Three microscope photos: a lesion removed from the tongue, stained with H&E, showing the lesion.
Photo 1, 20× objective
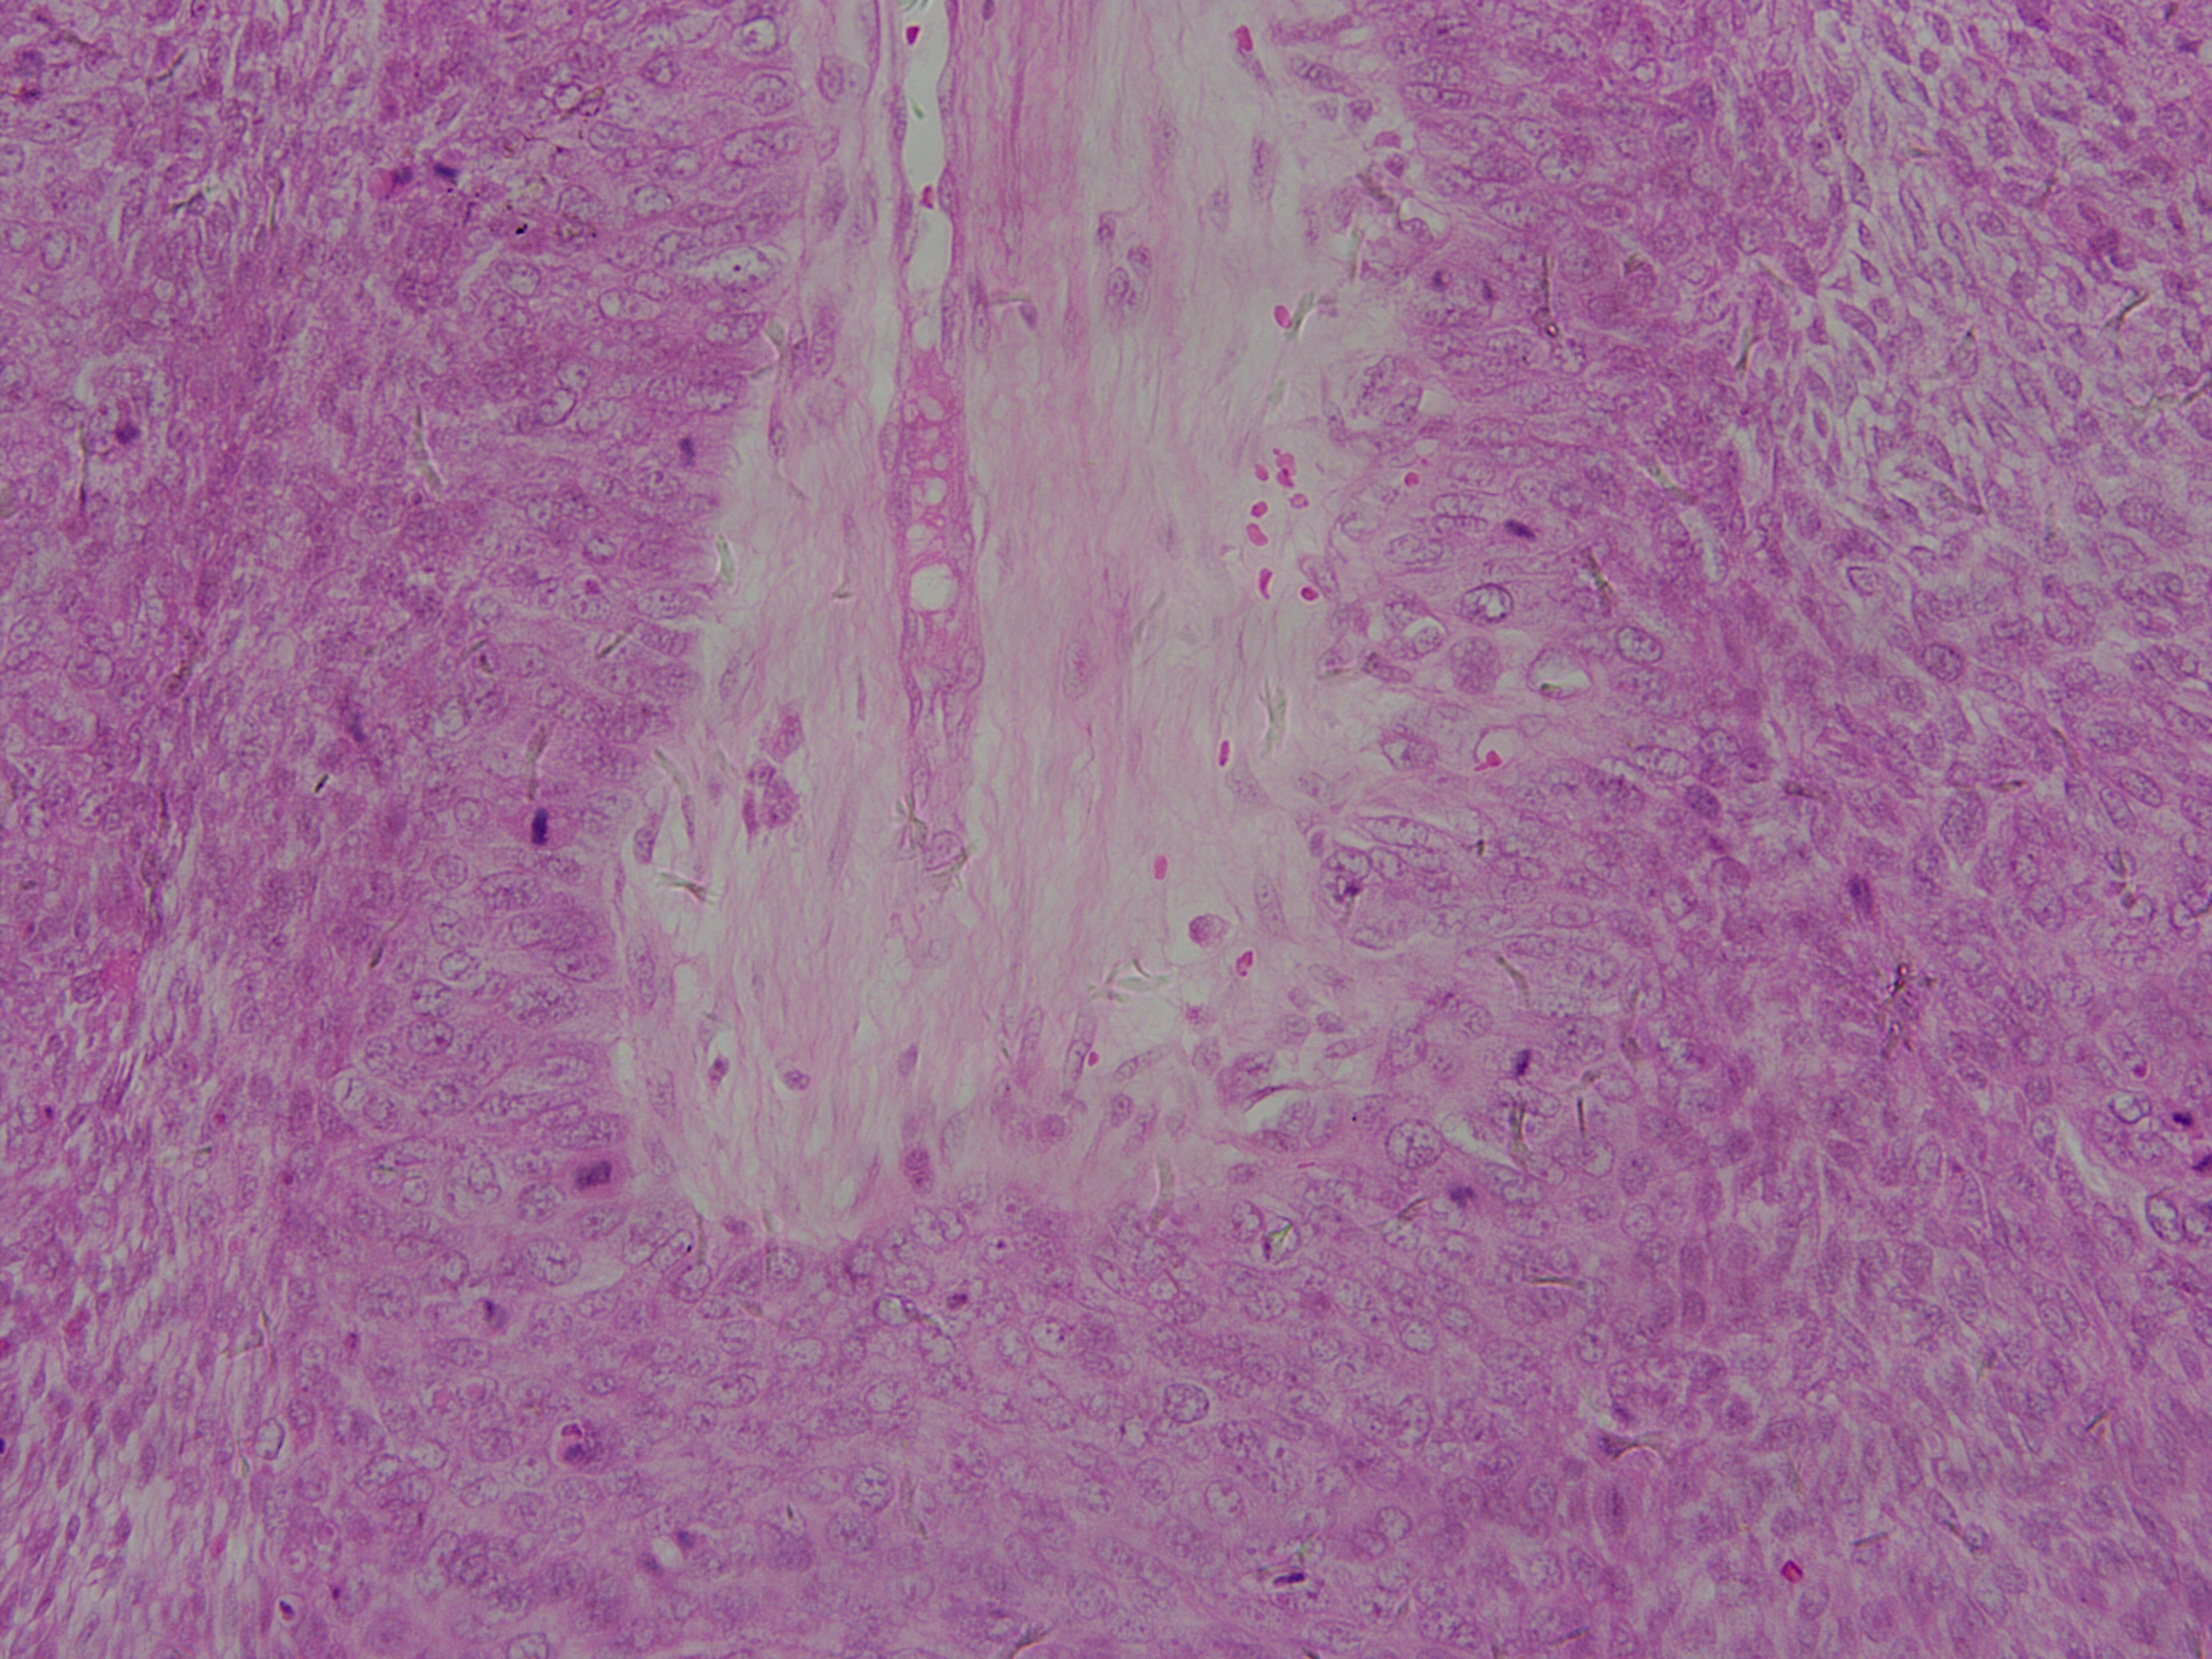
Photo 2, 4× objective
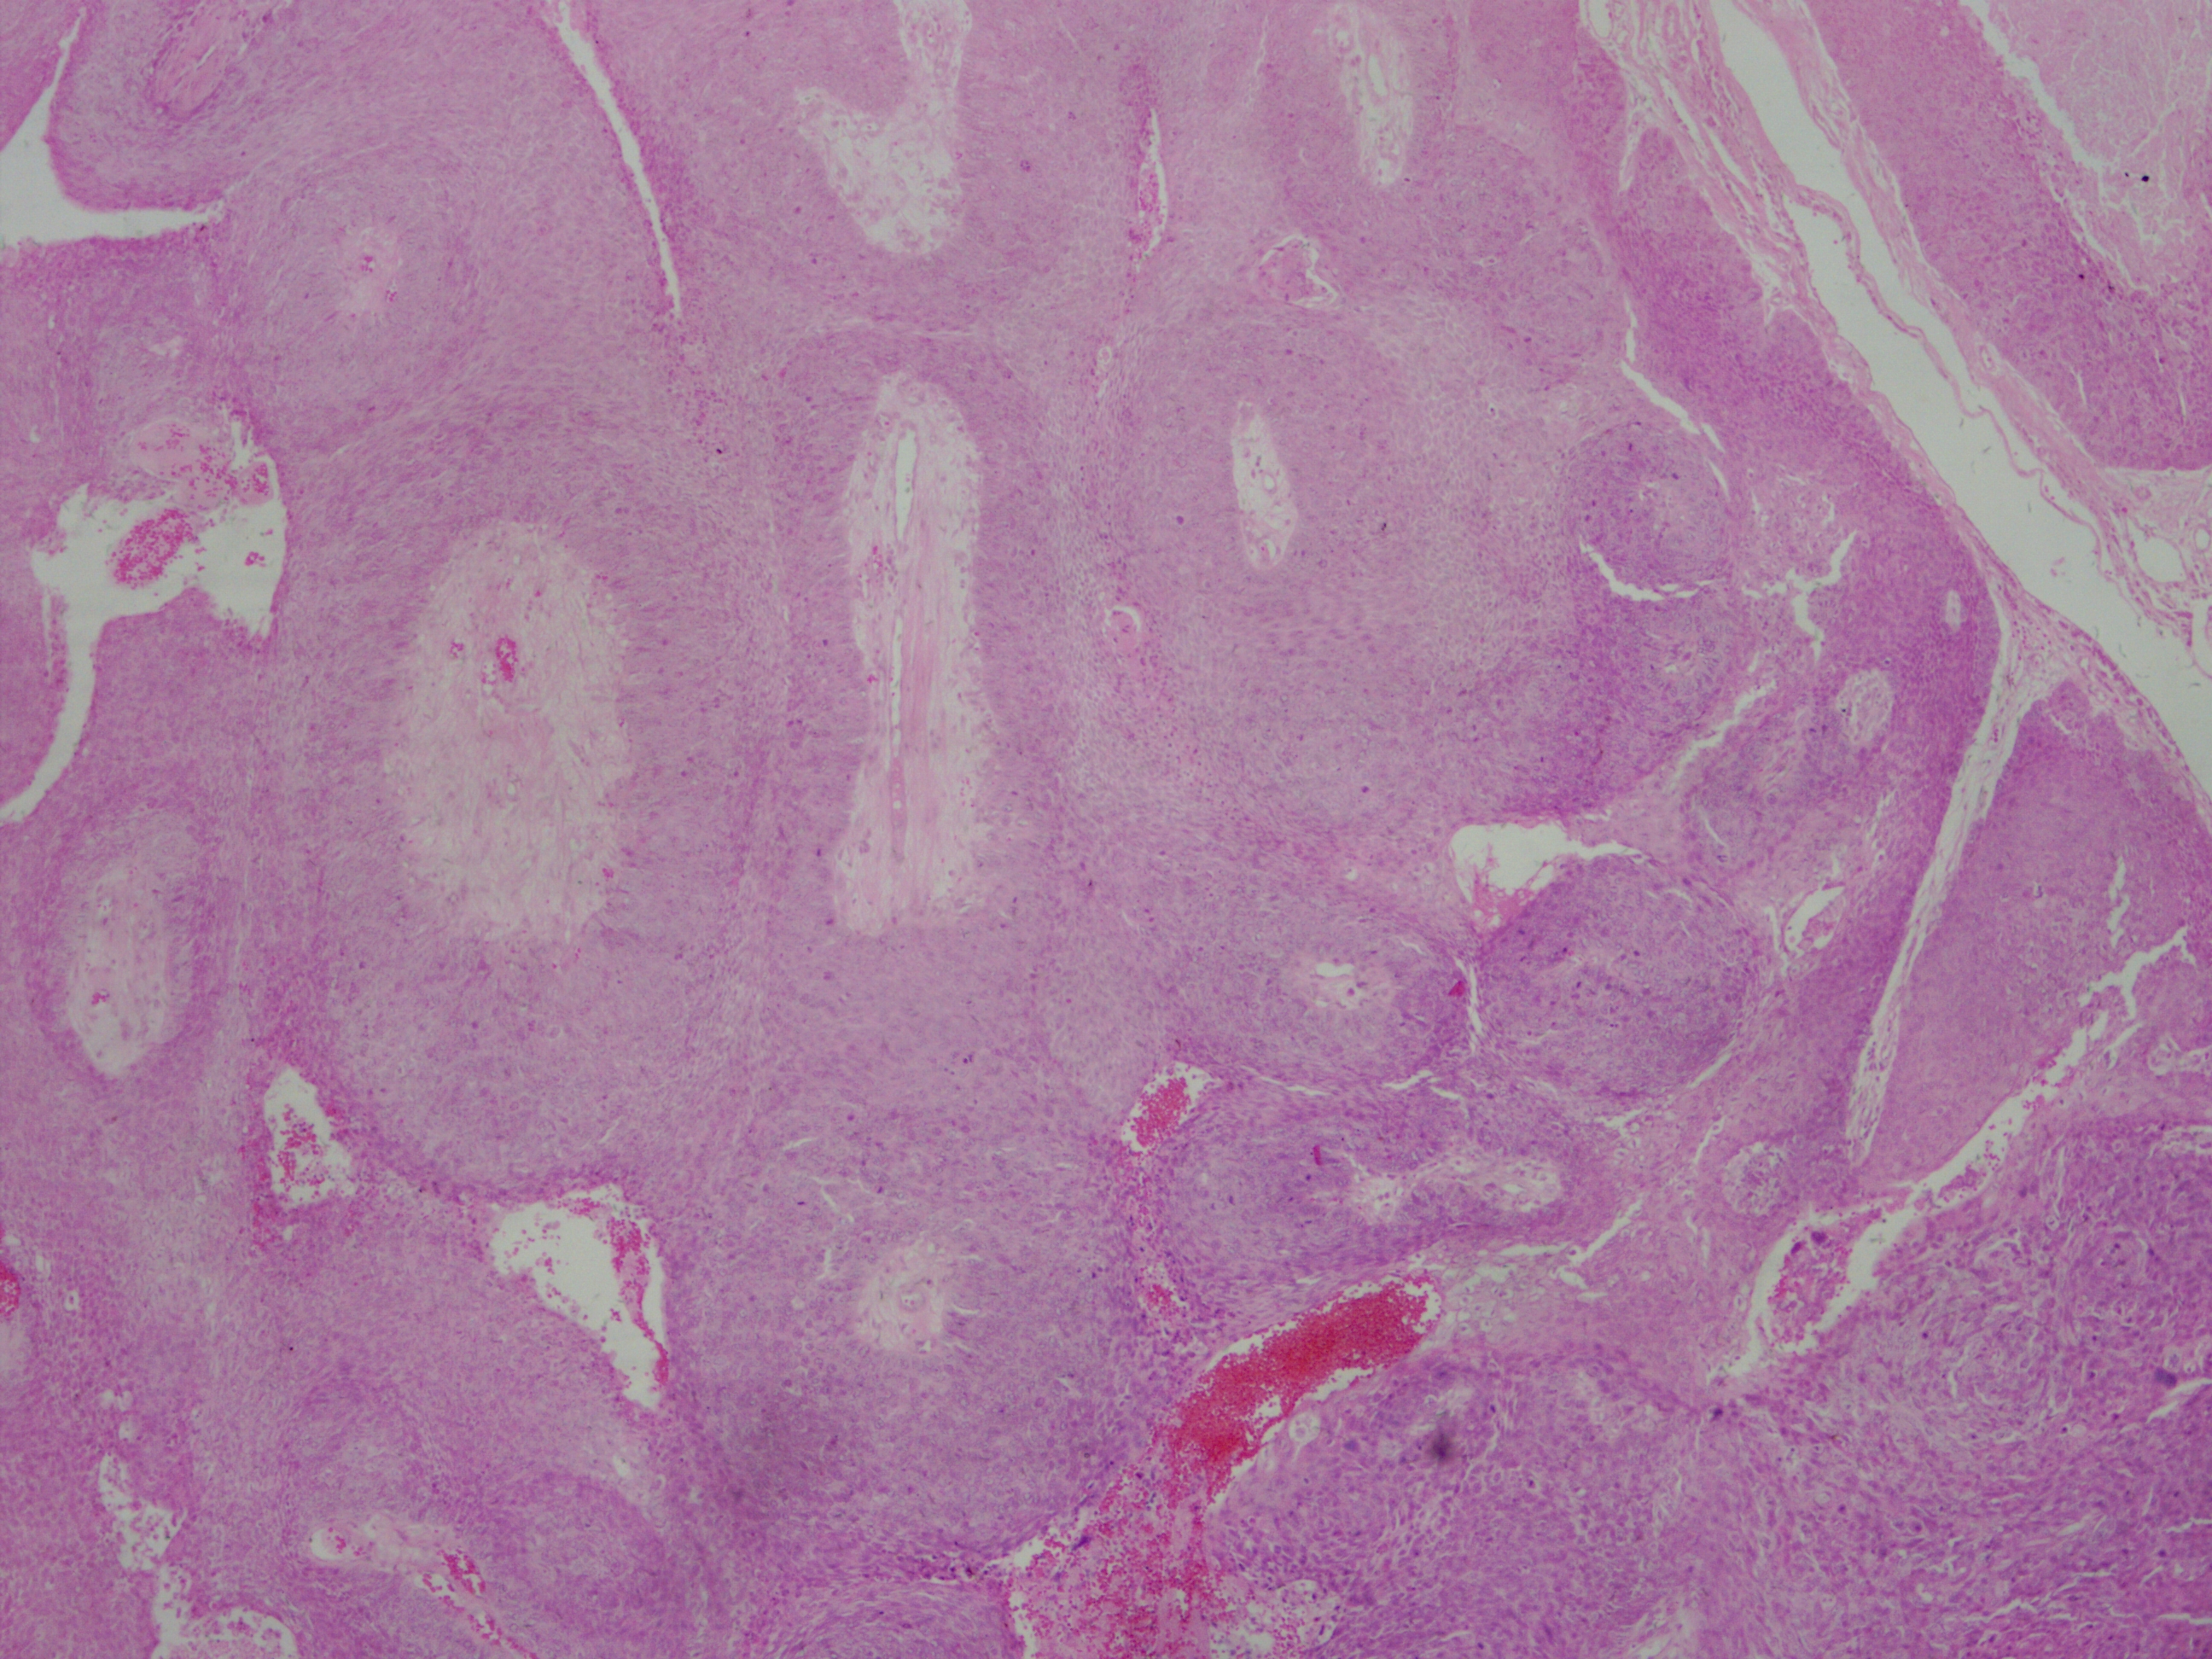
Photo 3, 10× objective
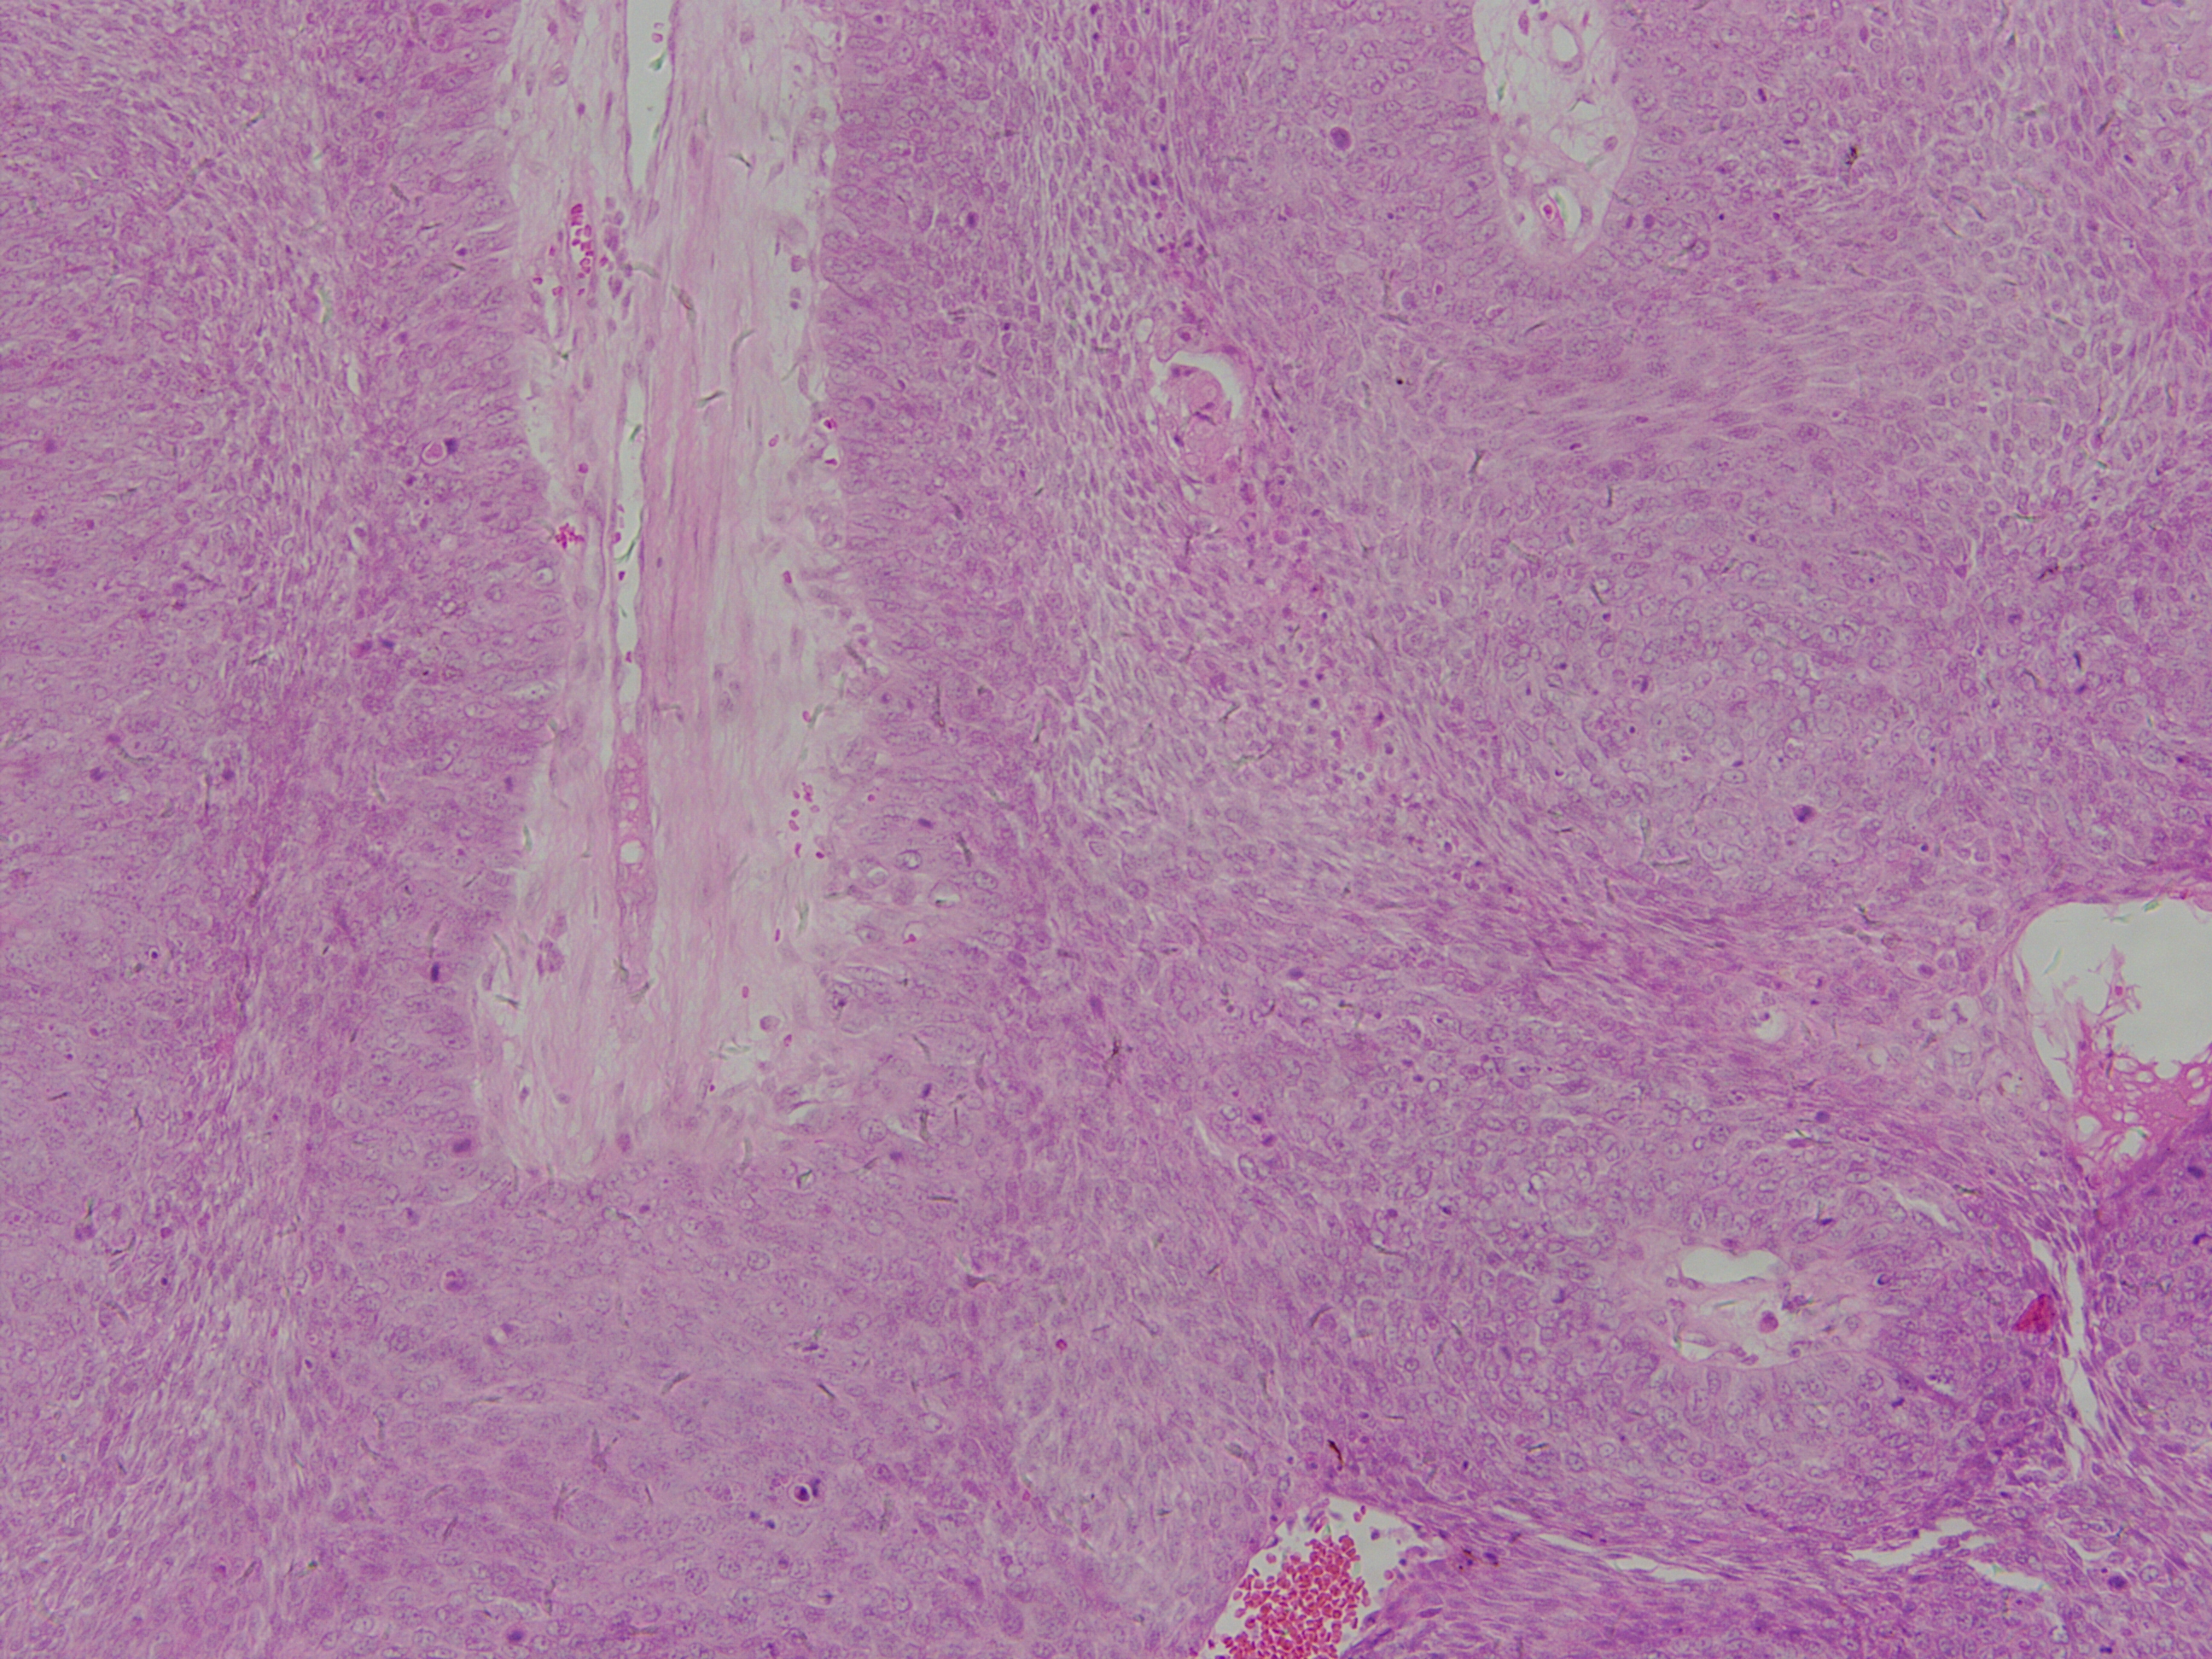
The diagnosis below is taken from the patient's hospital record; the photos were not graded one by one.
The diagnosis is squamous cell carcinoma (SCC), moderately differentiated.